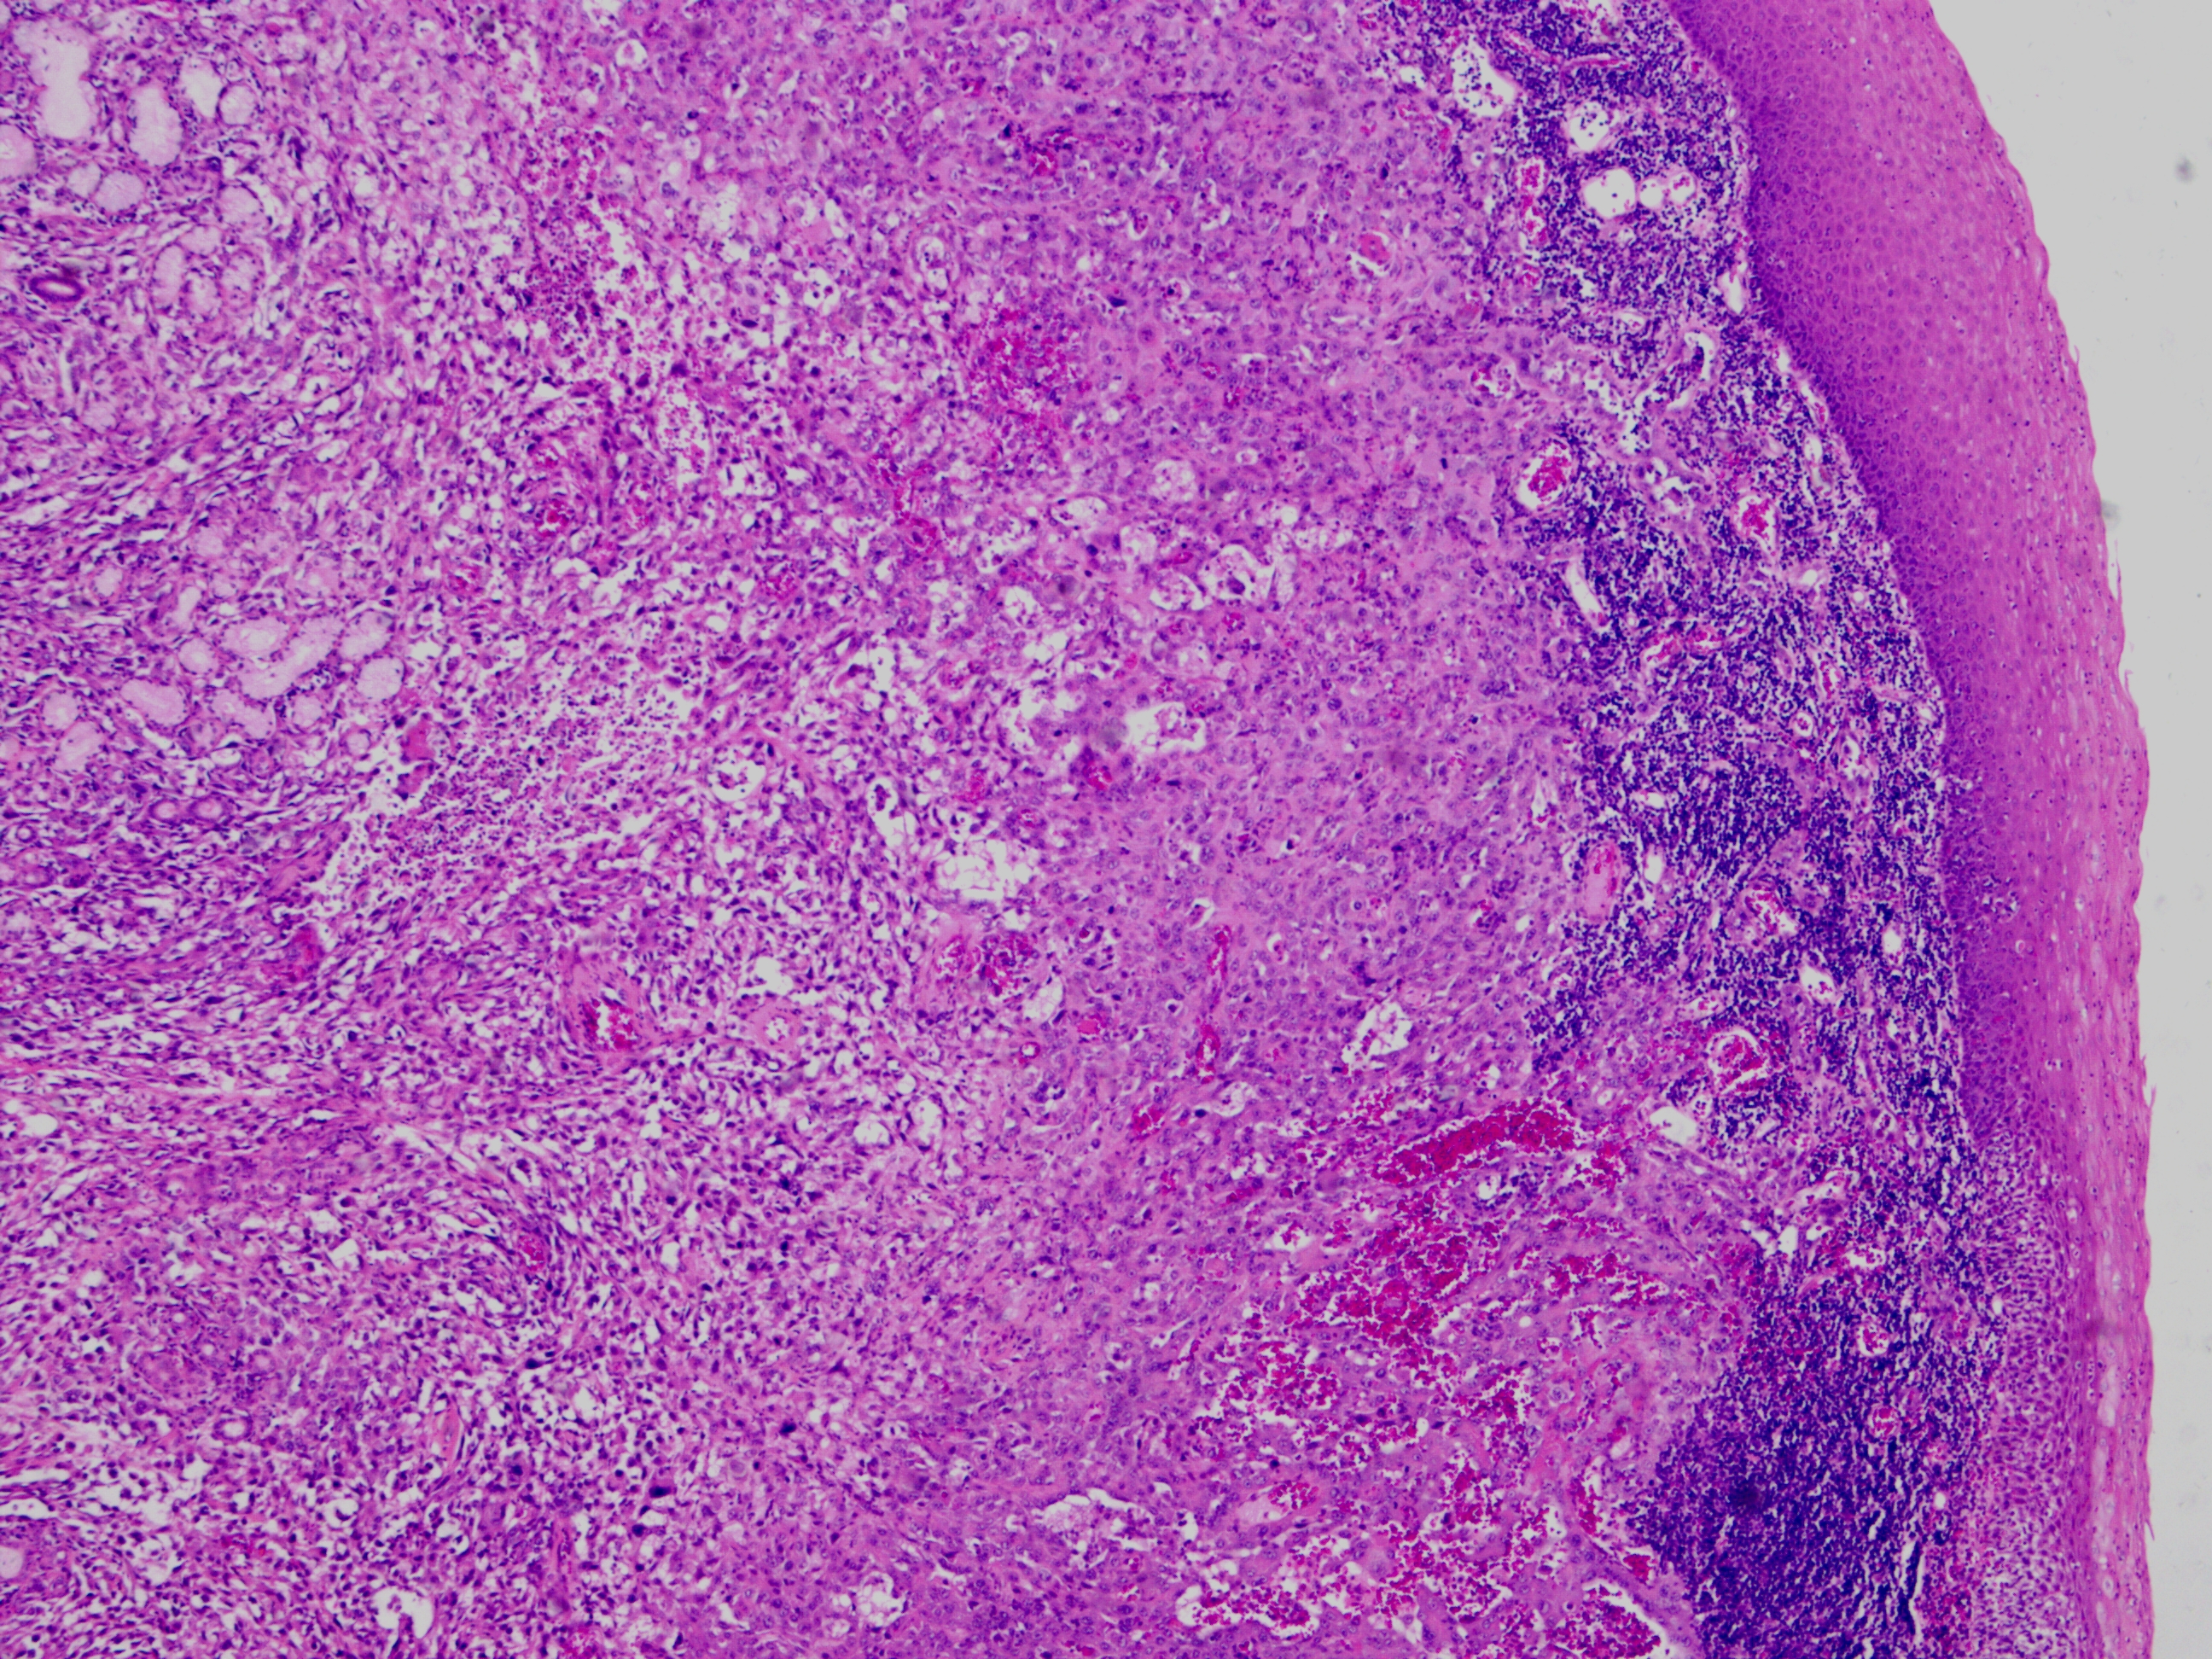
Above: 4× objective.
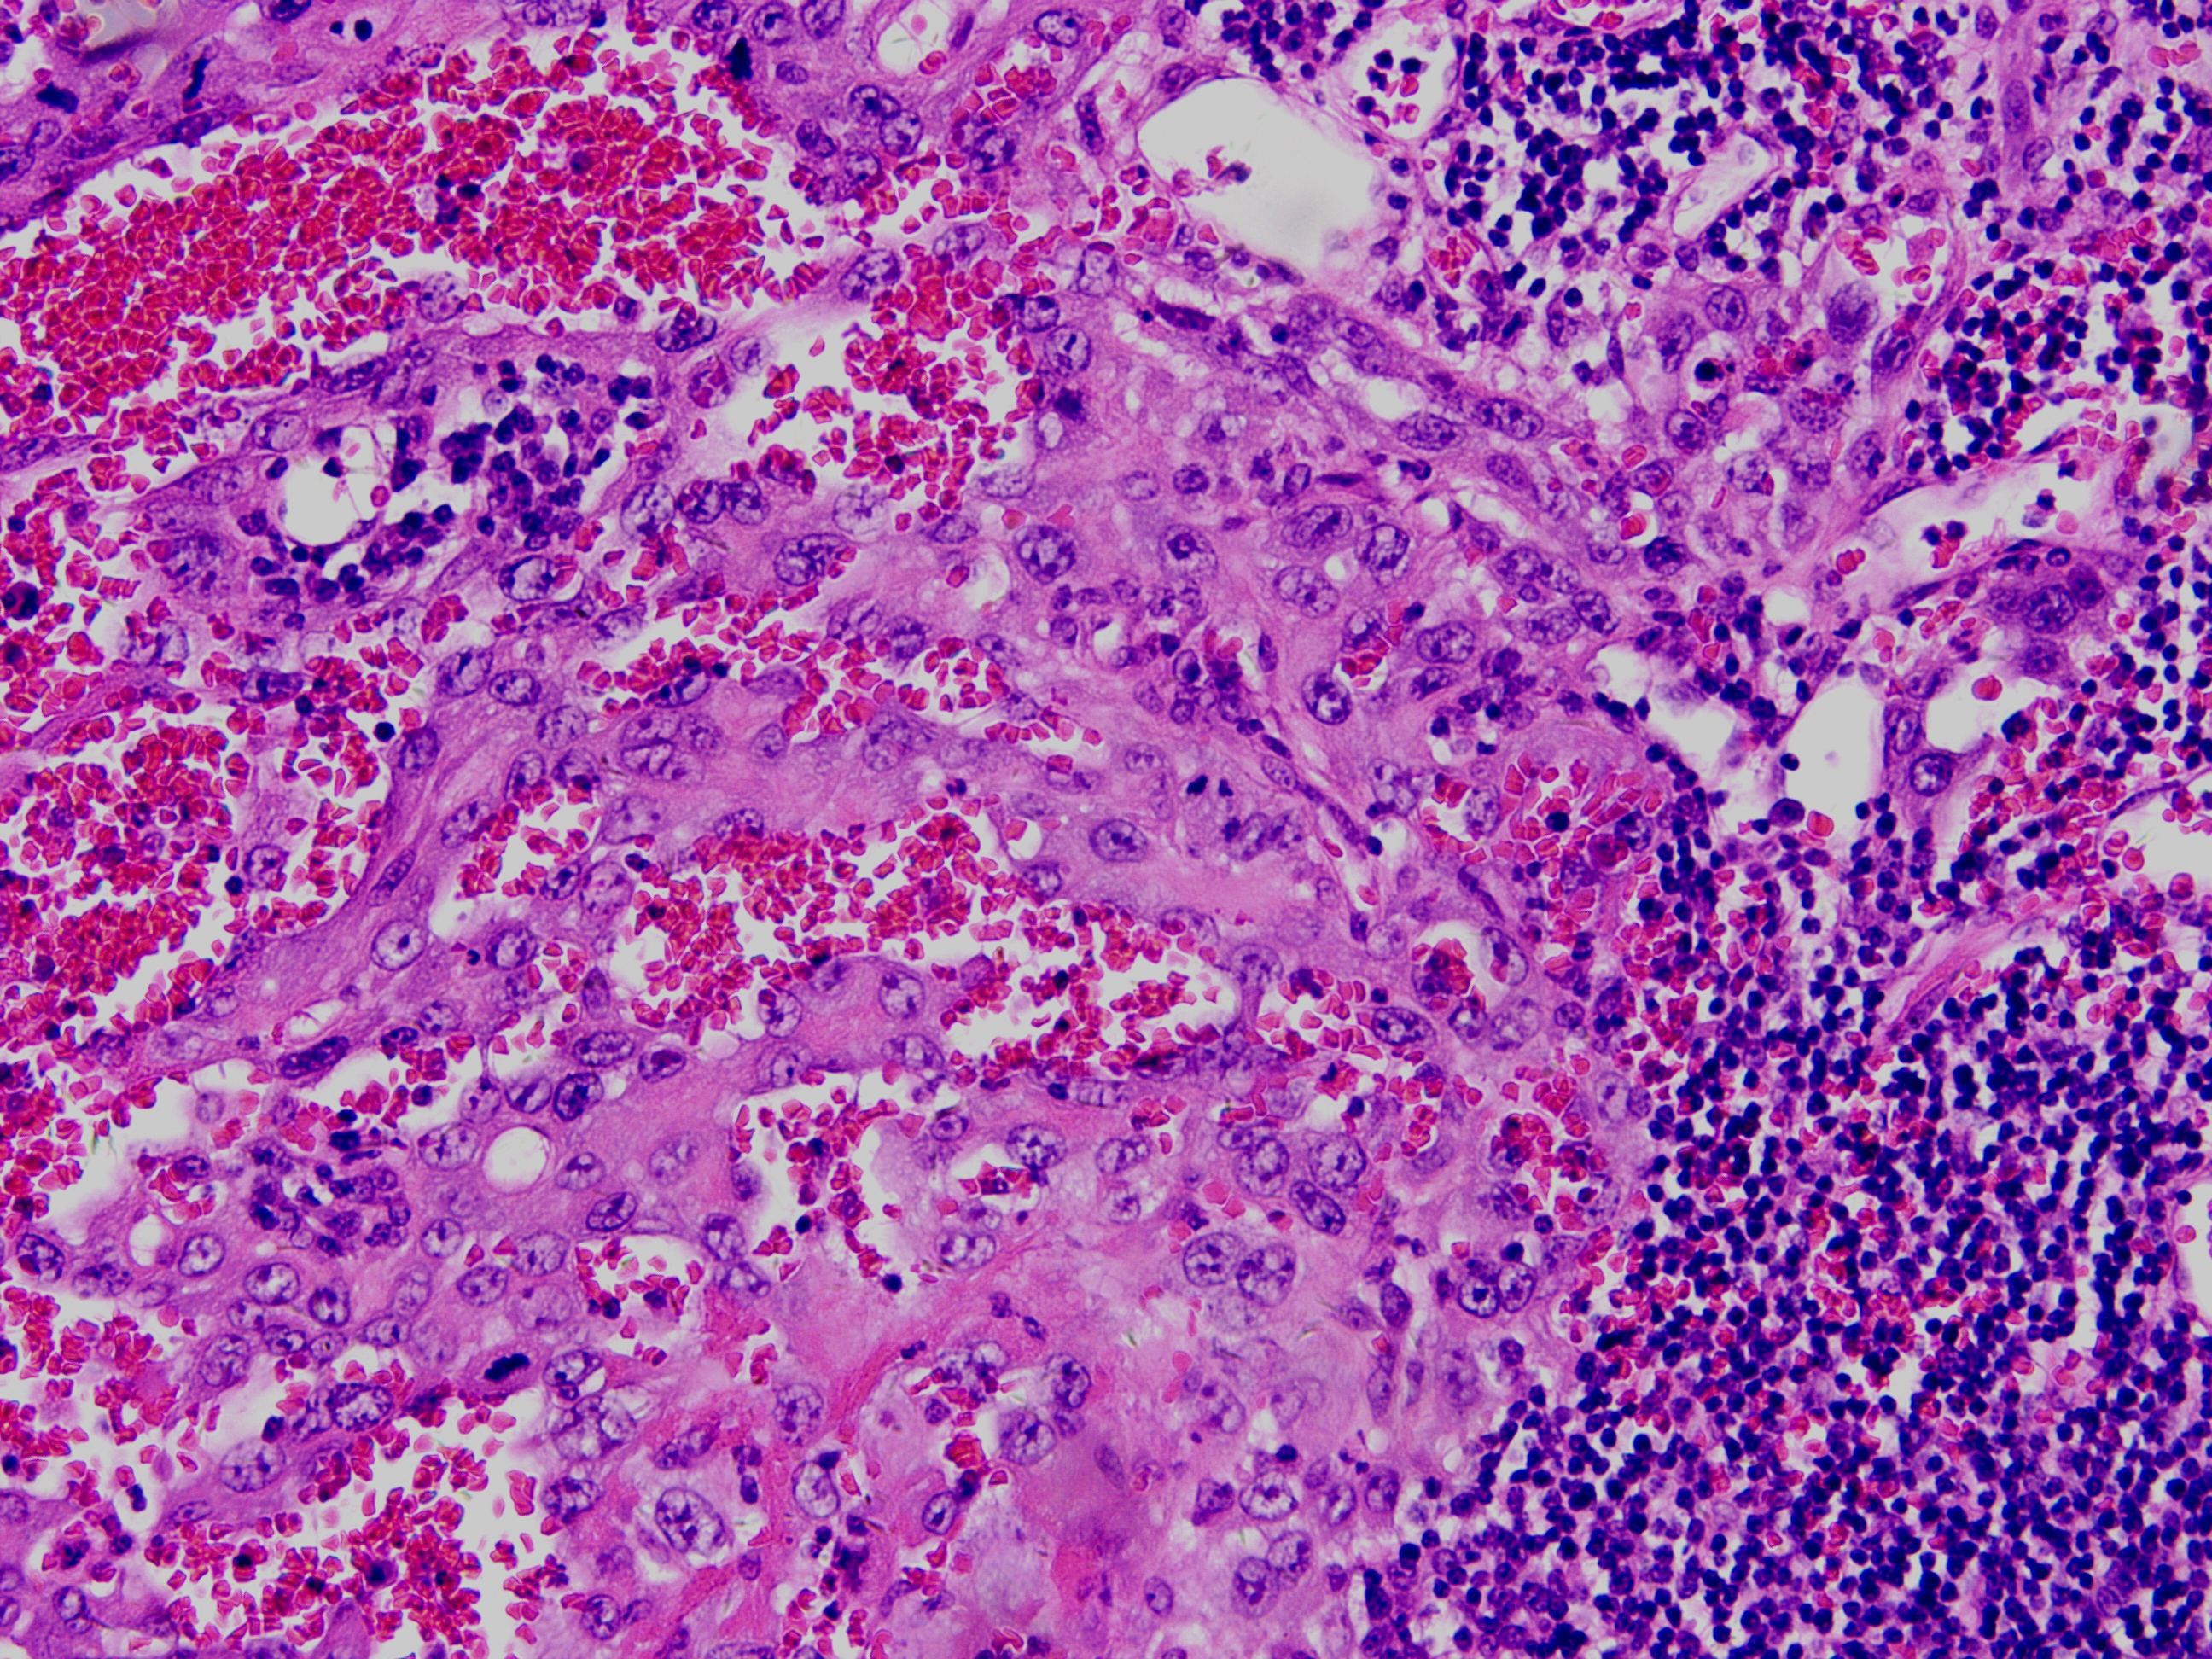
Above: 20× objective.
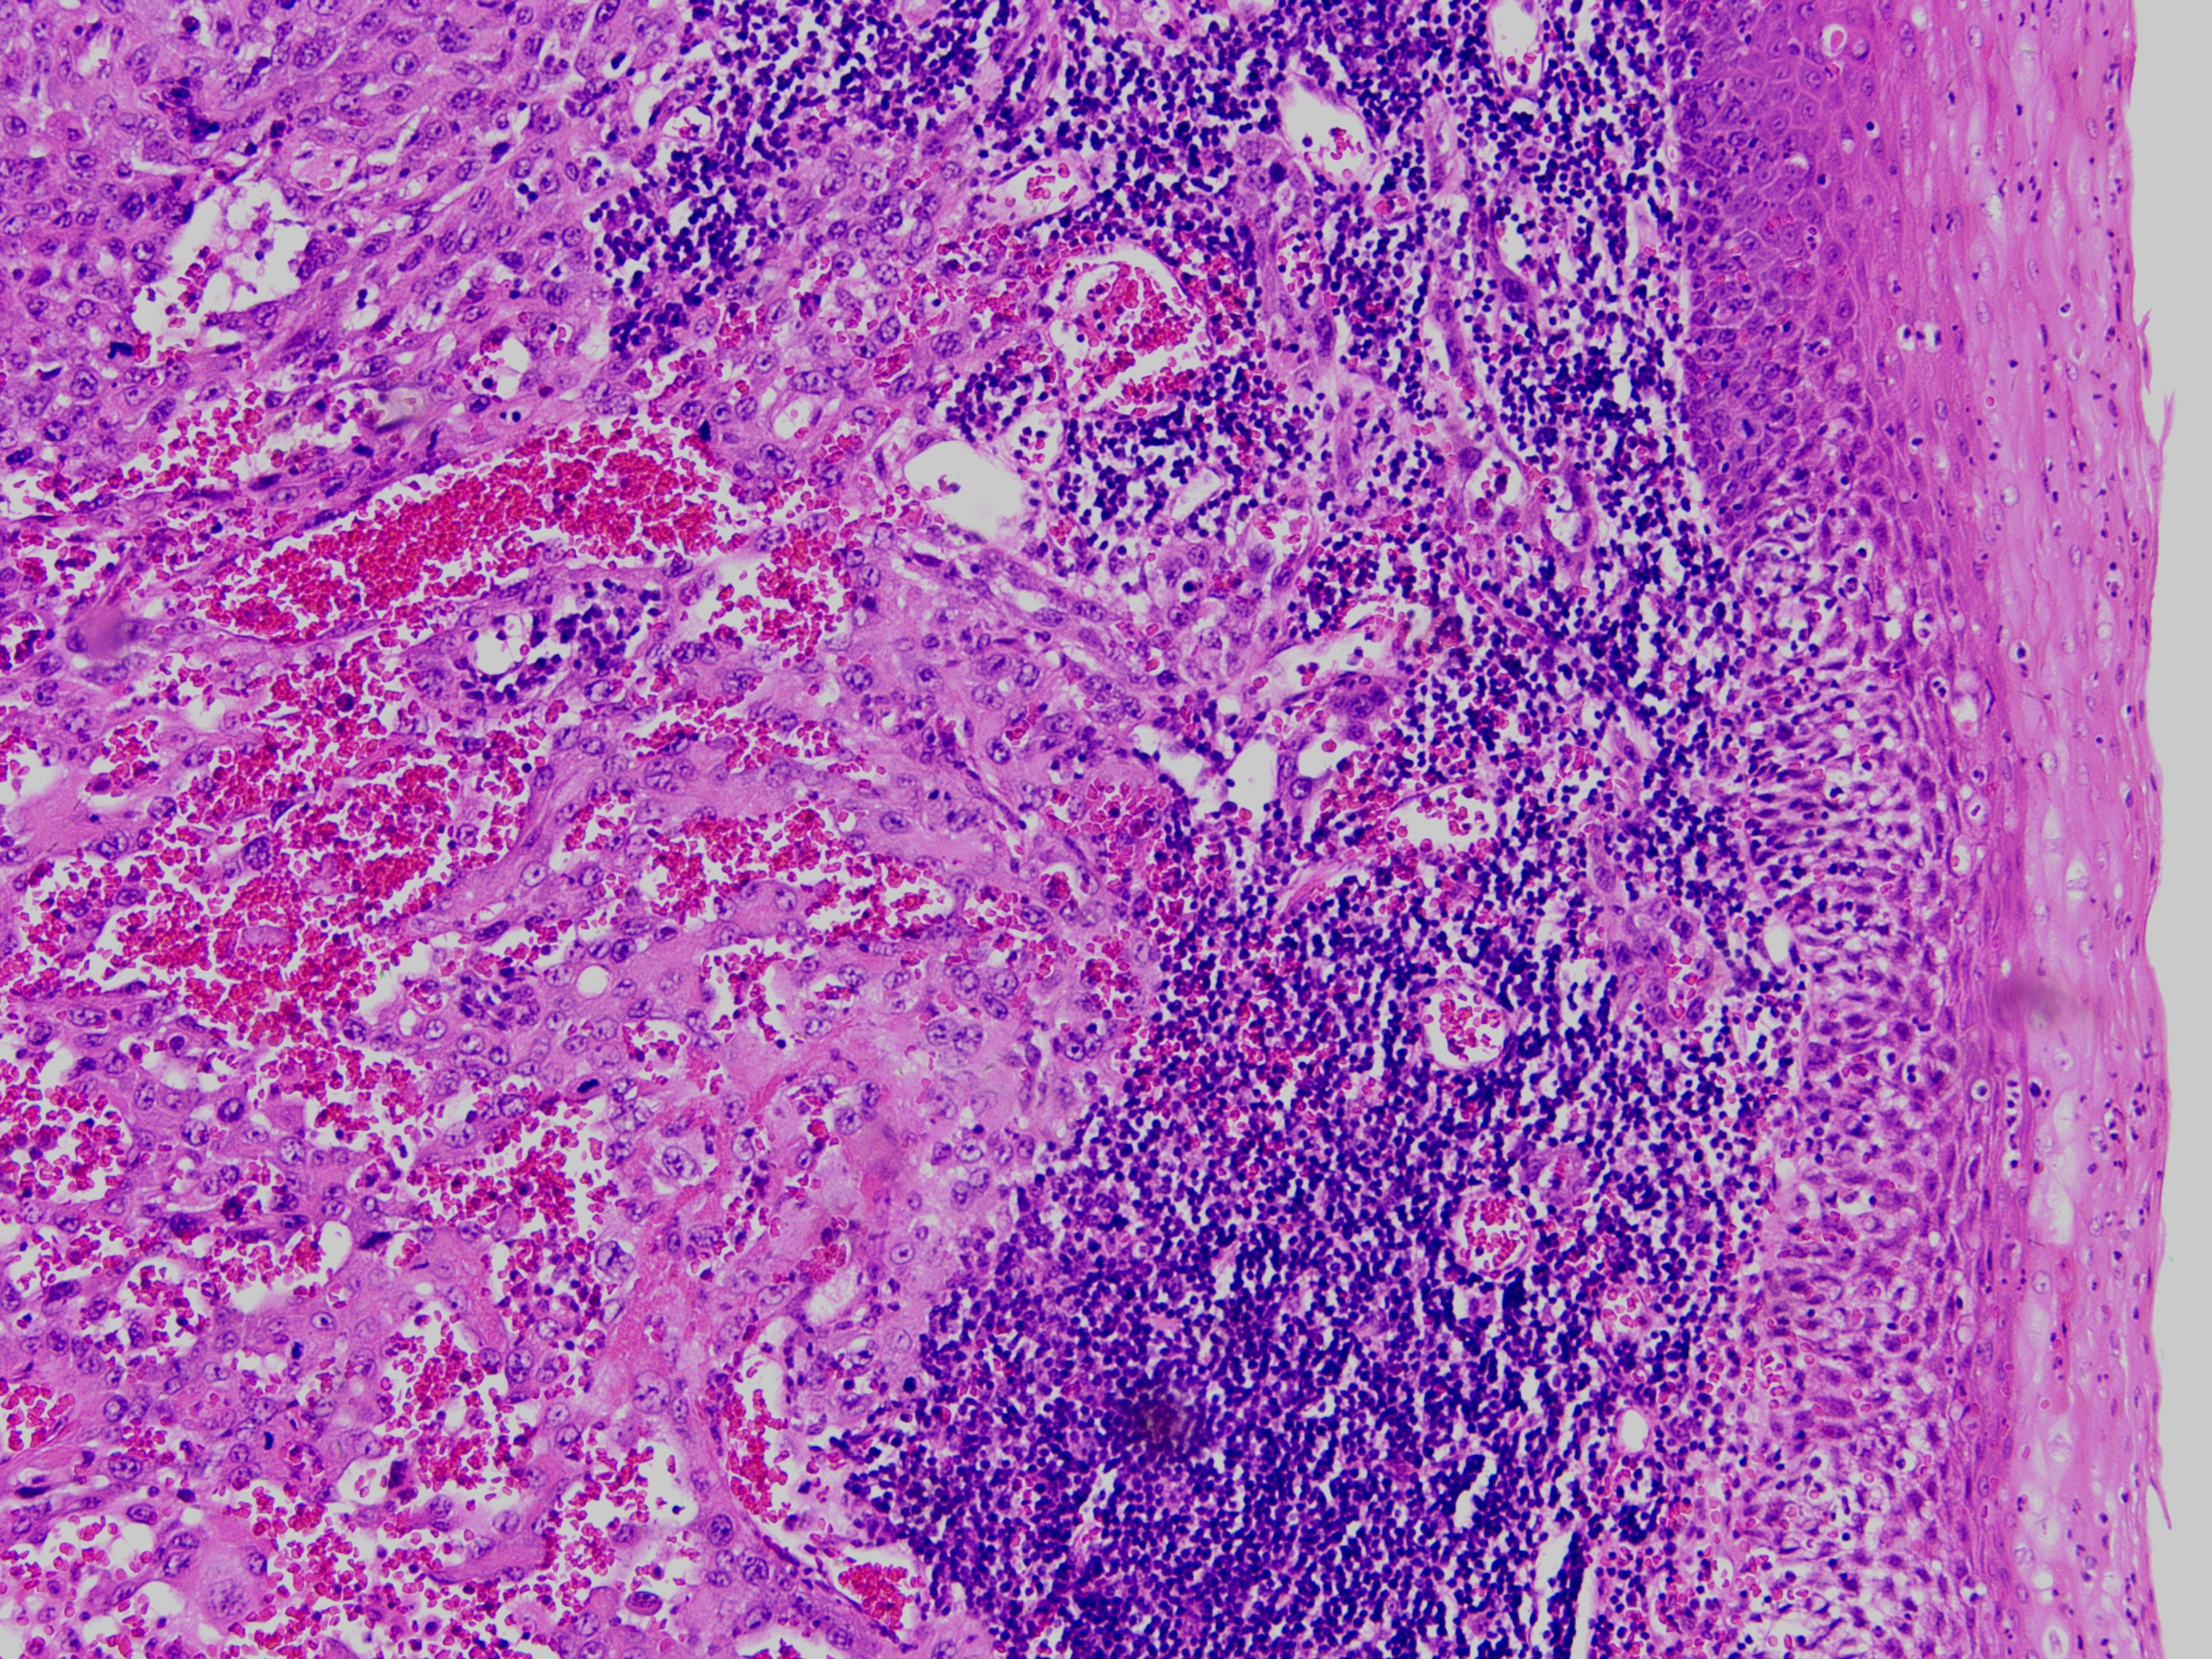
Above: 10× objective.
H&E section from the tongue showing the tumor.
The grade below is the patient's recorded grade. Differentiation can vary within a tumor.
The tumor was diagnosed as squamous cell carcinoma (SCC), poorly differentiated.